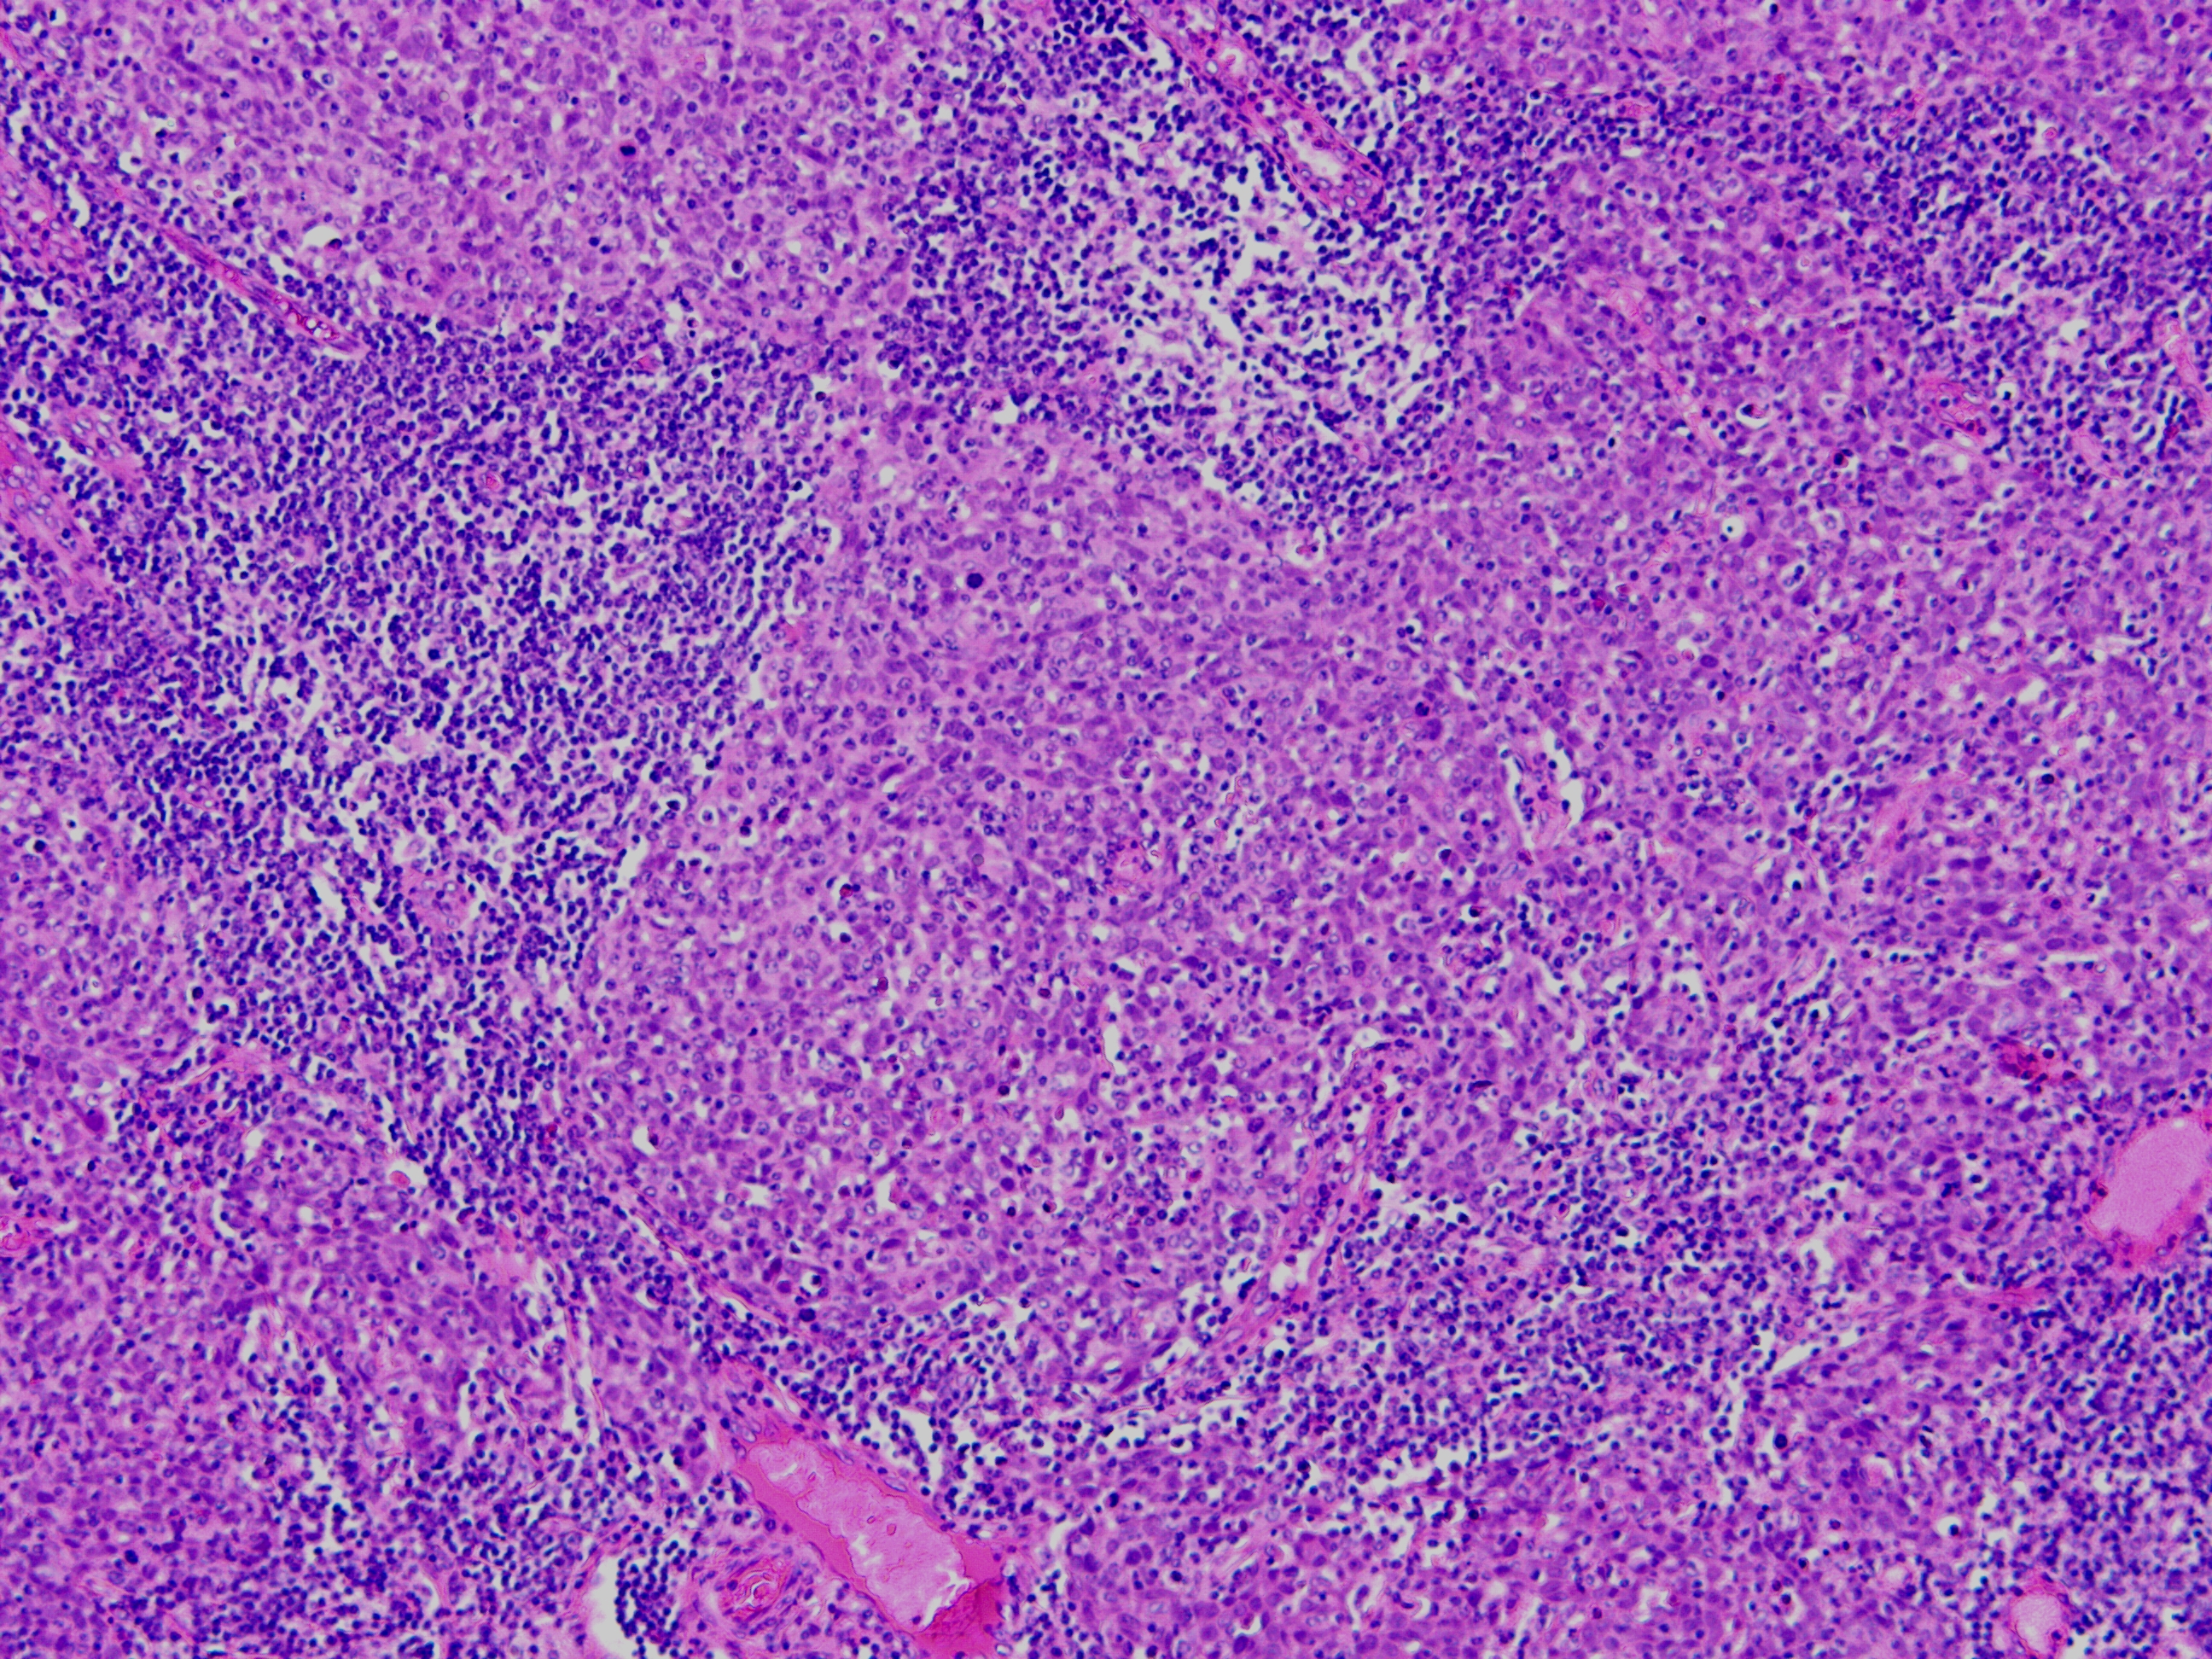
Figure 1. H&E, original magnification ×100.
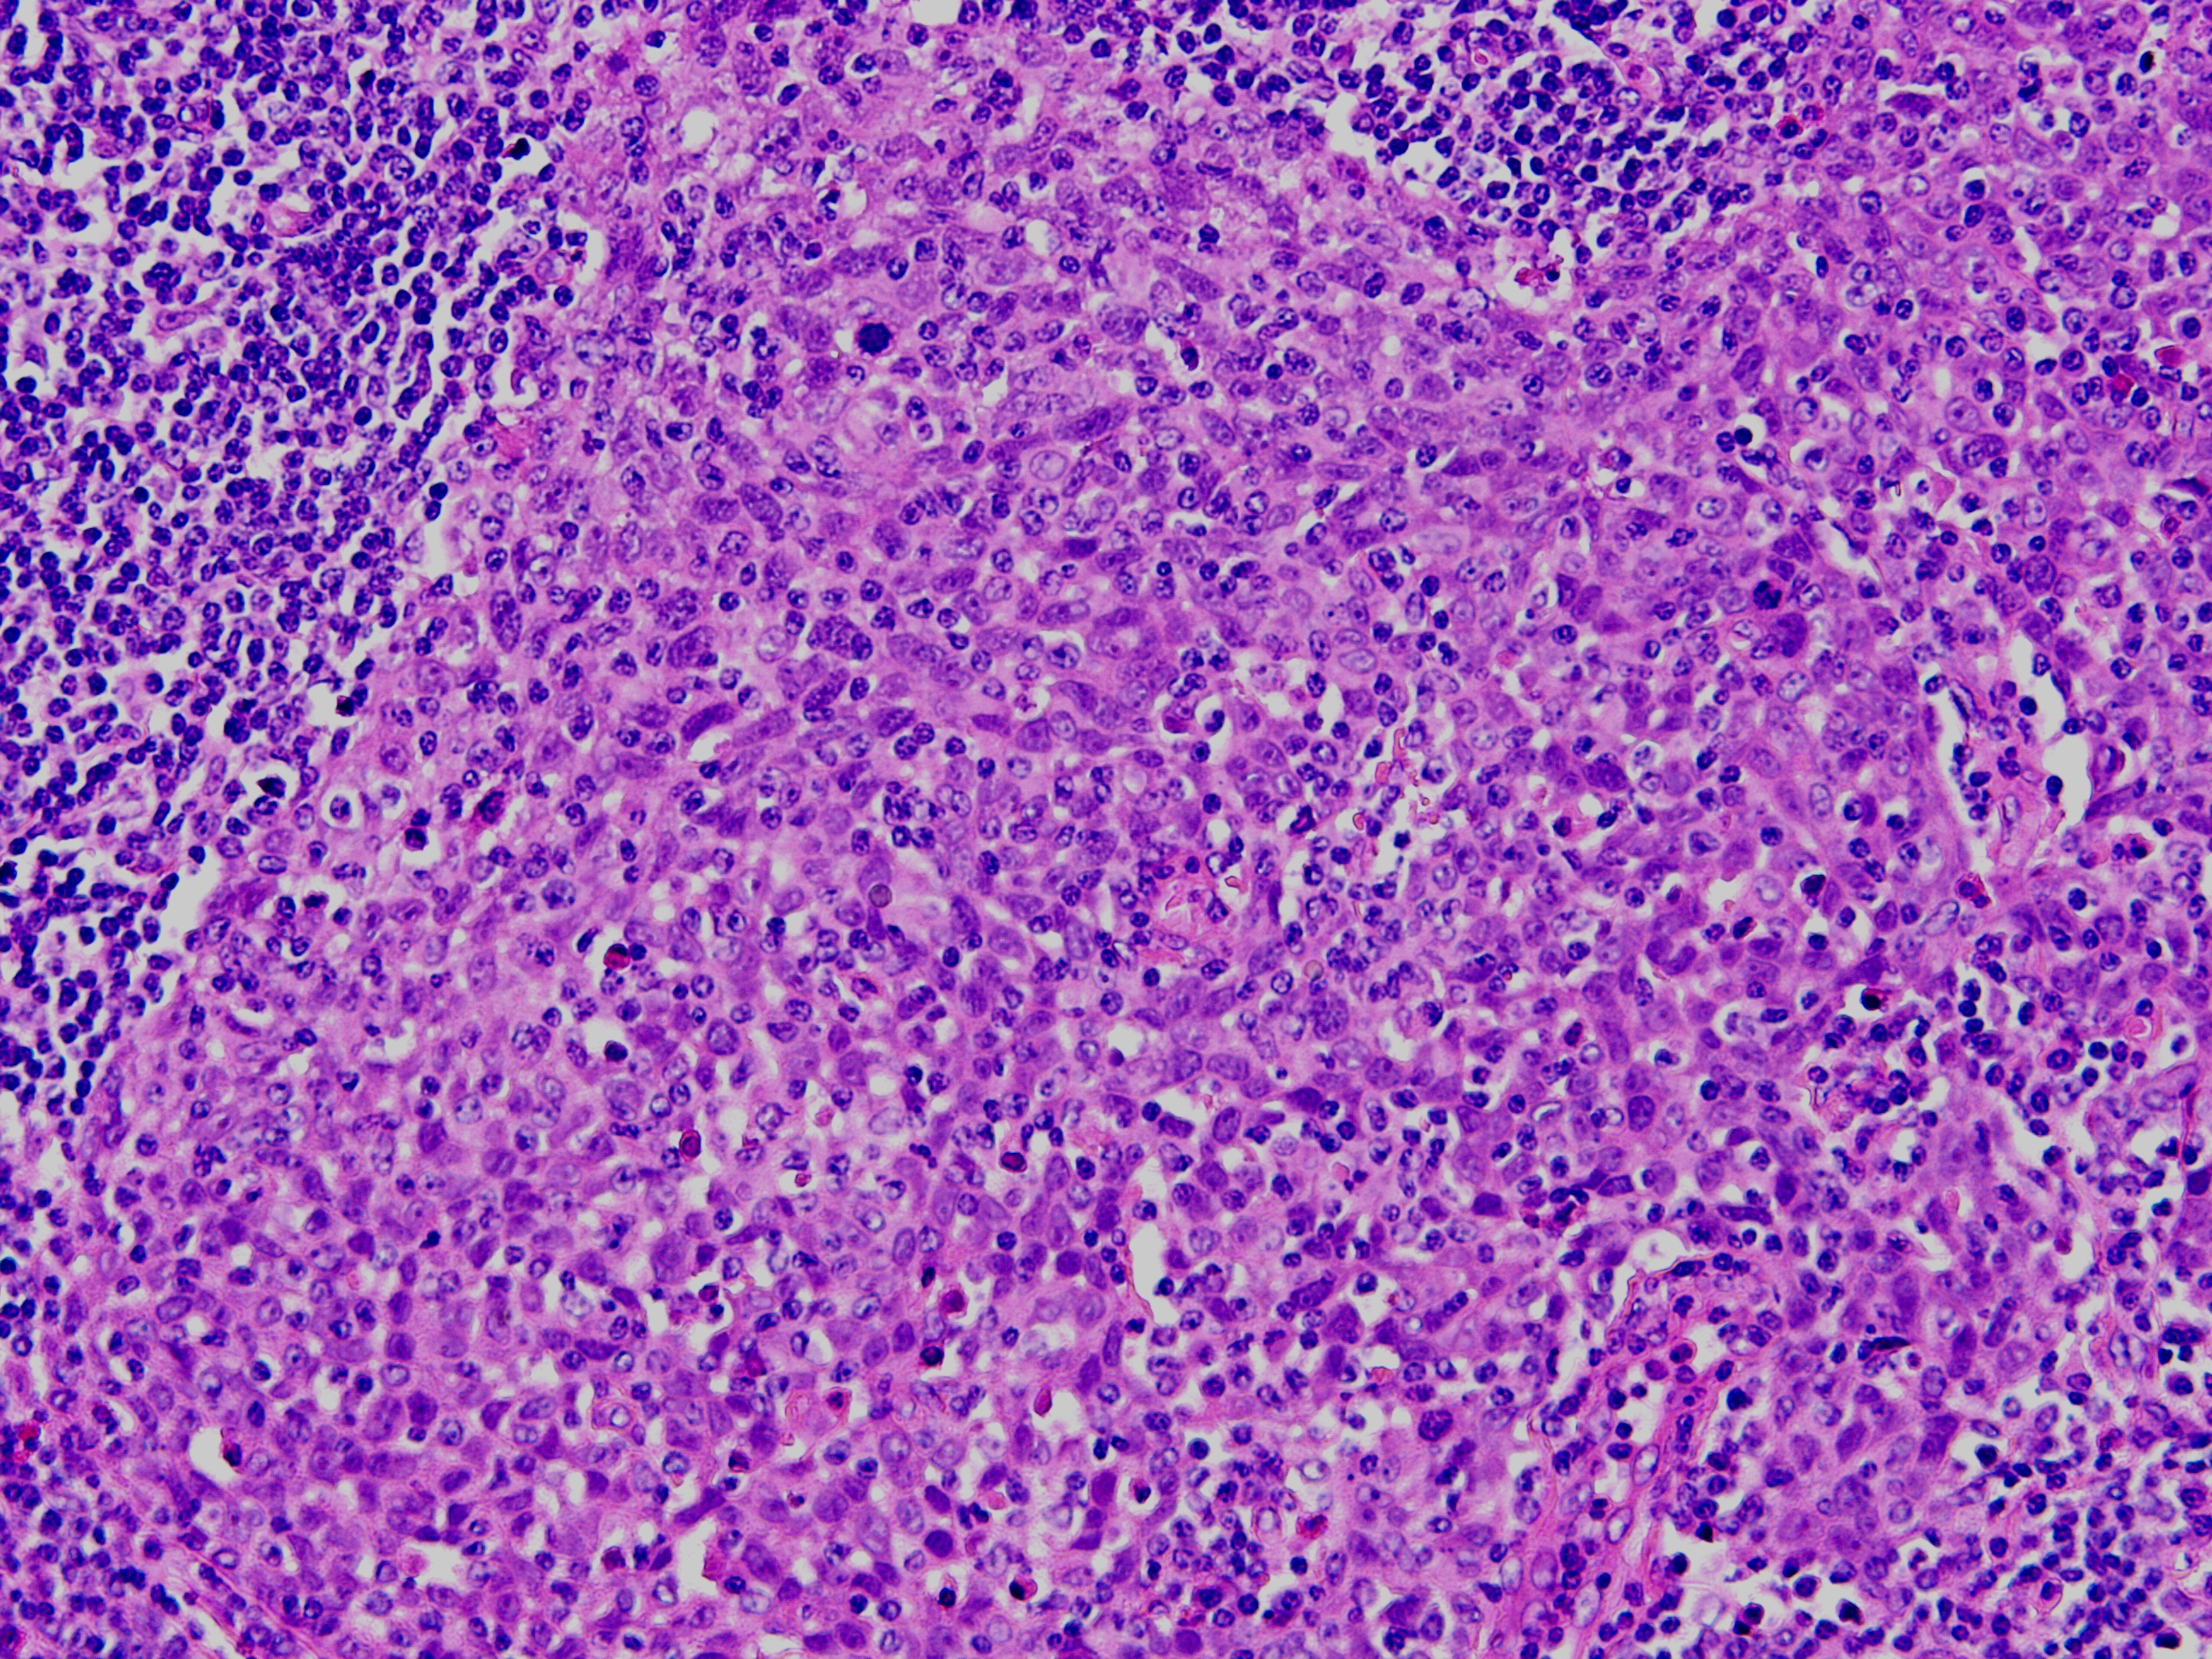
Figure 2. H&E, original magnification ×200.
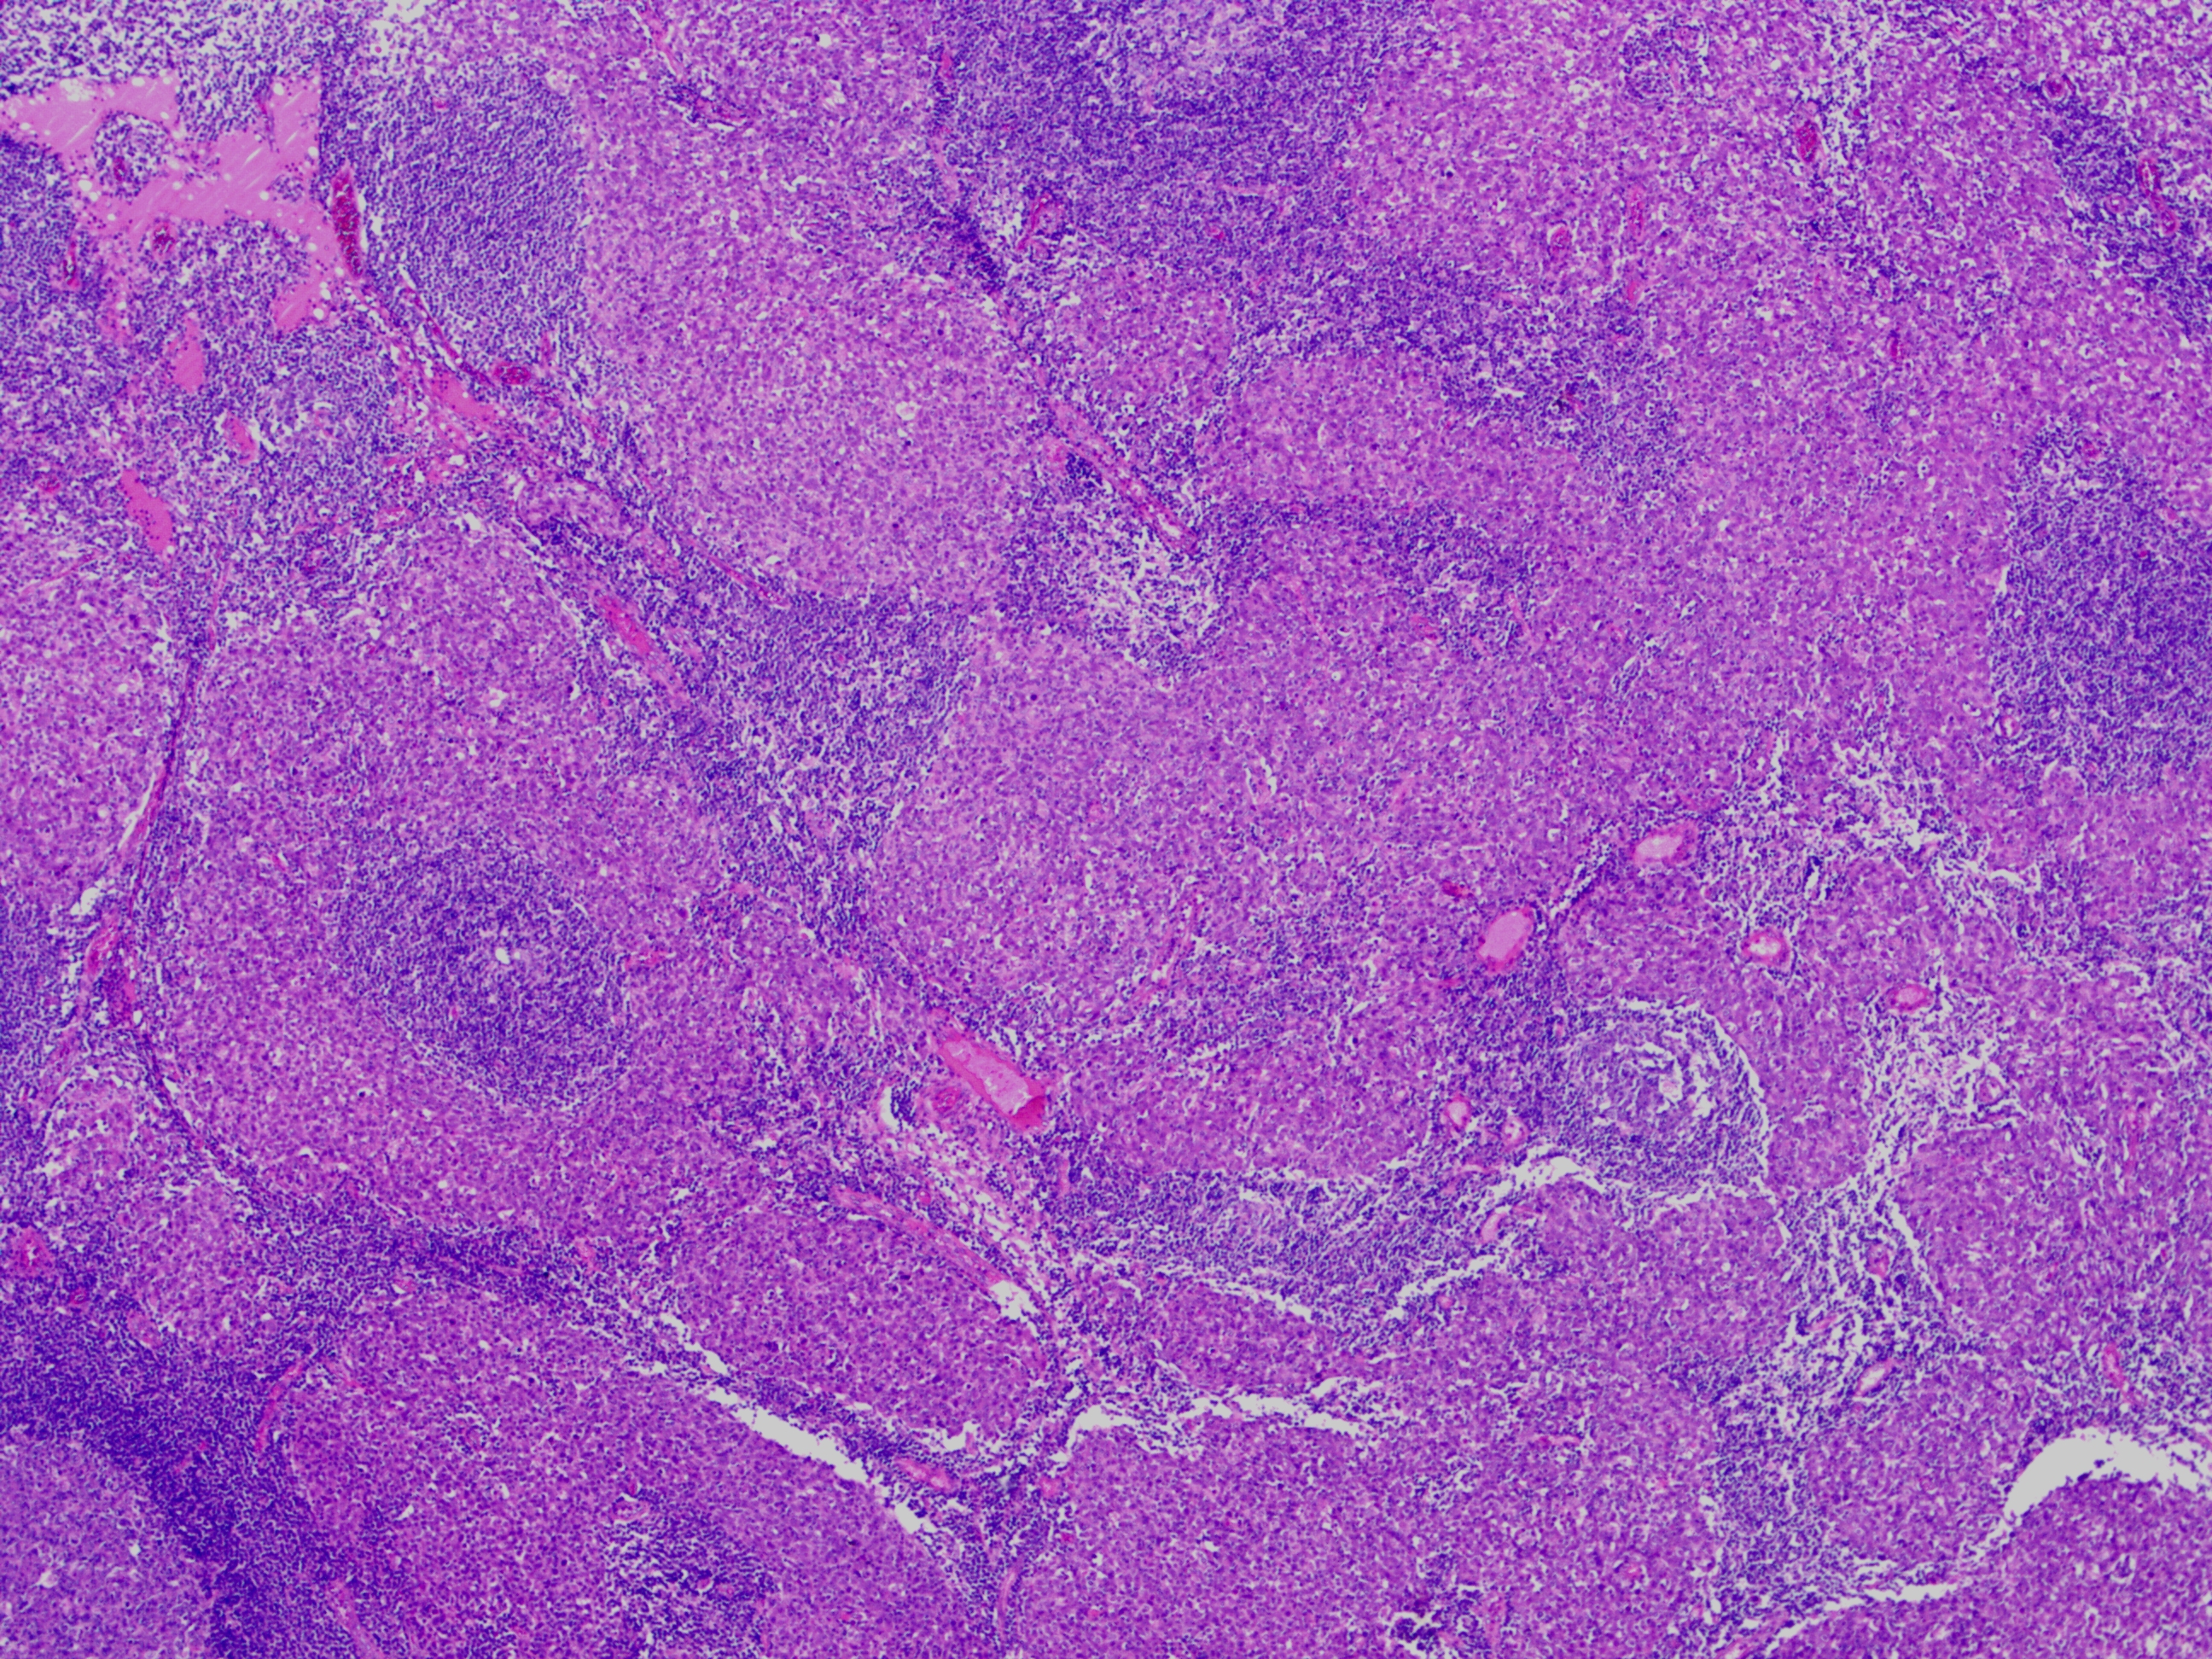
Figure 3. H&E, original magnification ×40.
Formalin-fixed, paraffin-embedded tissue from the mouth or throat, stained with H&E; three microscope photos from the tumor.
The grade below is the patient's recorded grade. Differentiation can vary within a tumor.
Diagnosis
Squamous cell carcinoma (SCC), poorly differentiated.